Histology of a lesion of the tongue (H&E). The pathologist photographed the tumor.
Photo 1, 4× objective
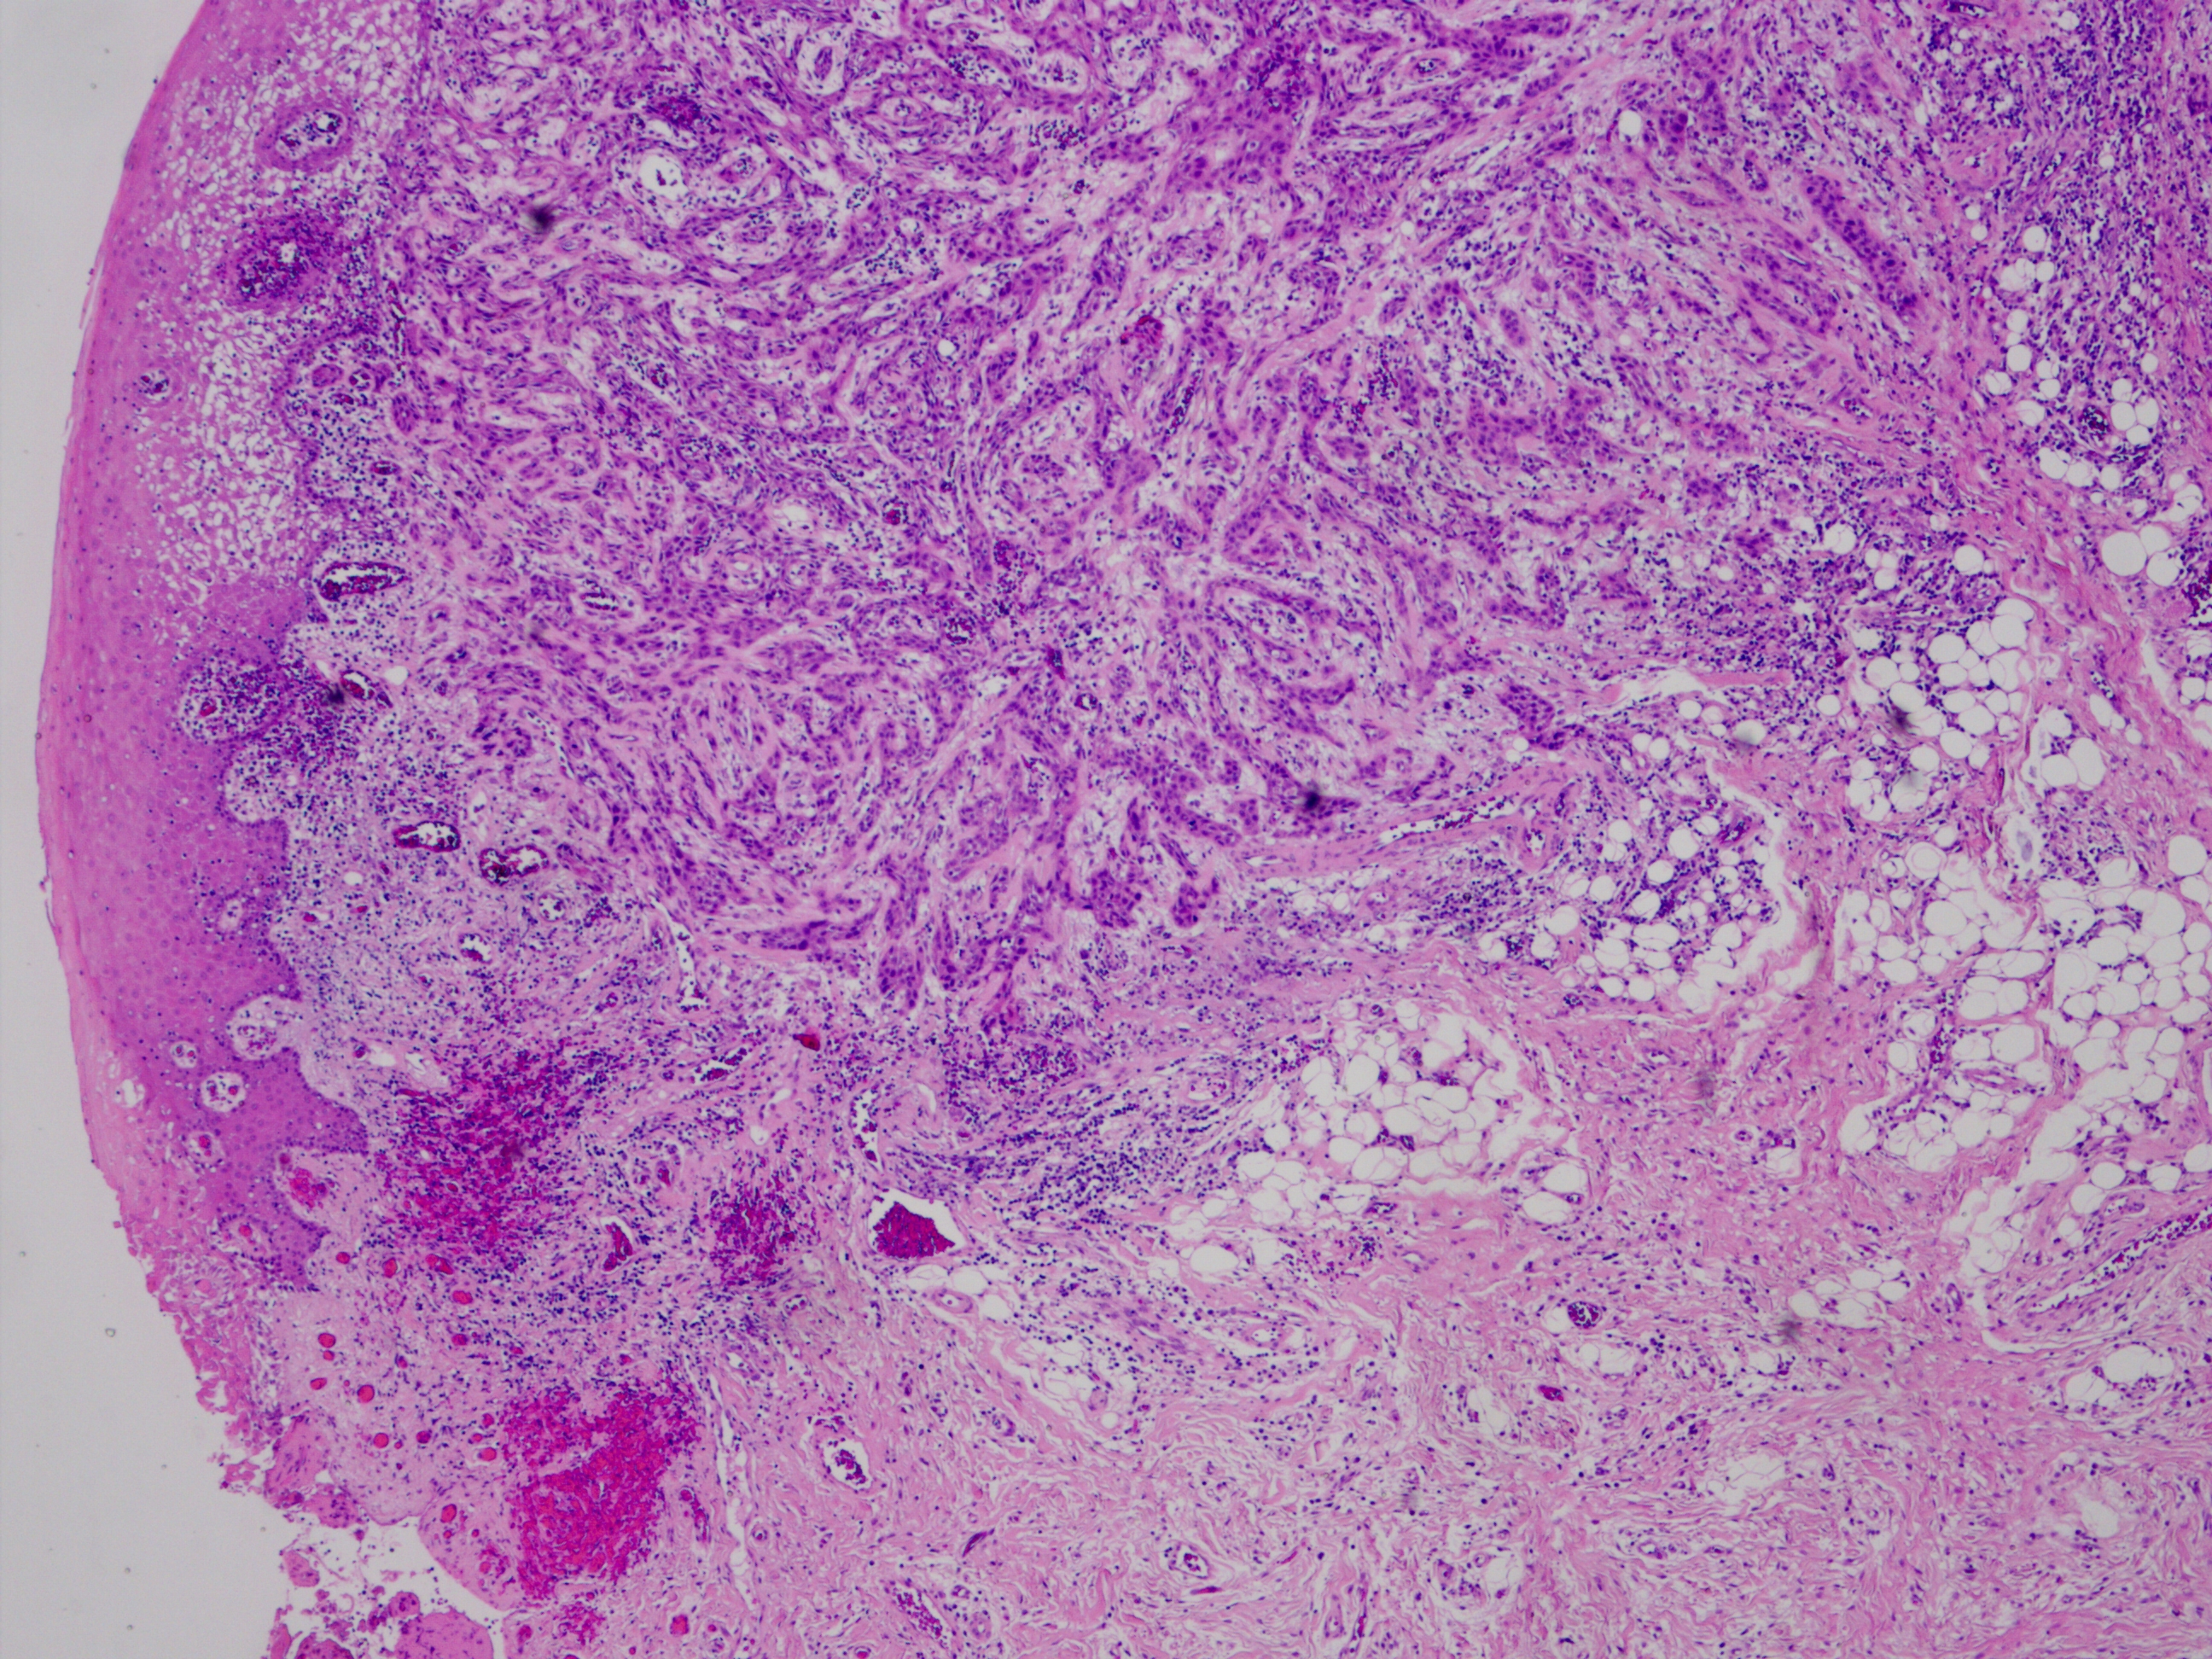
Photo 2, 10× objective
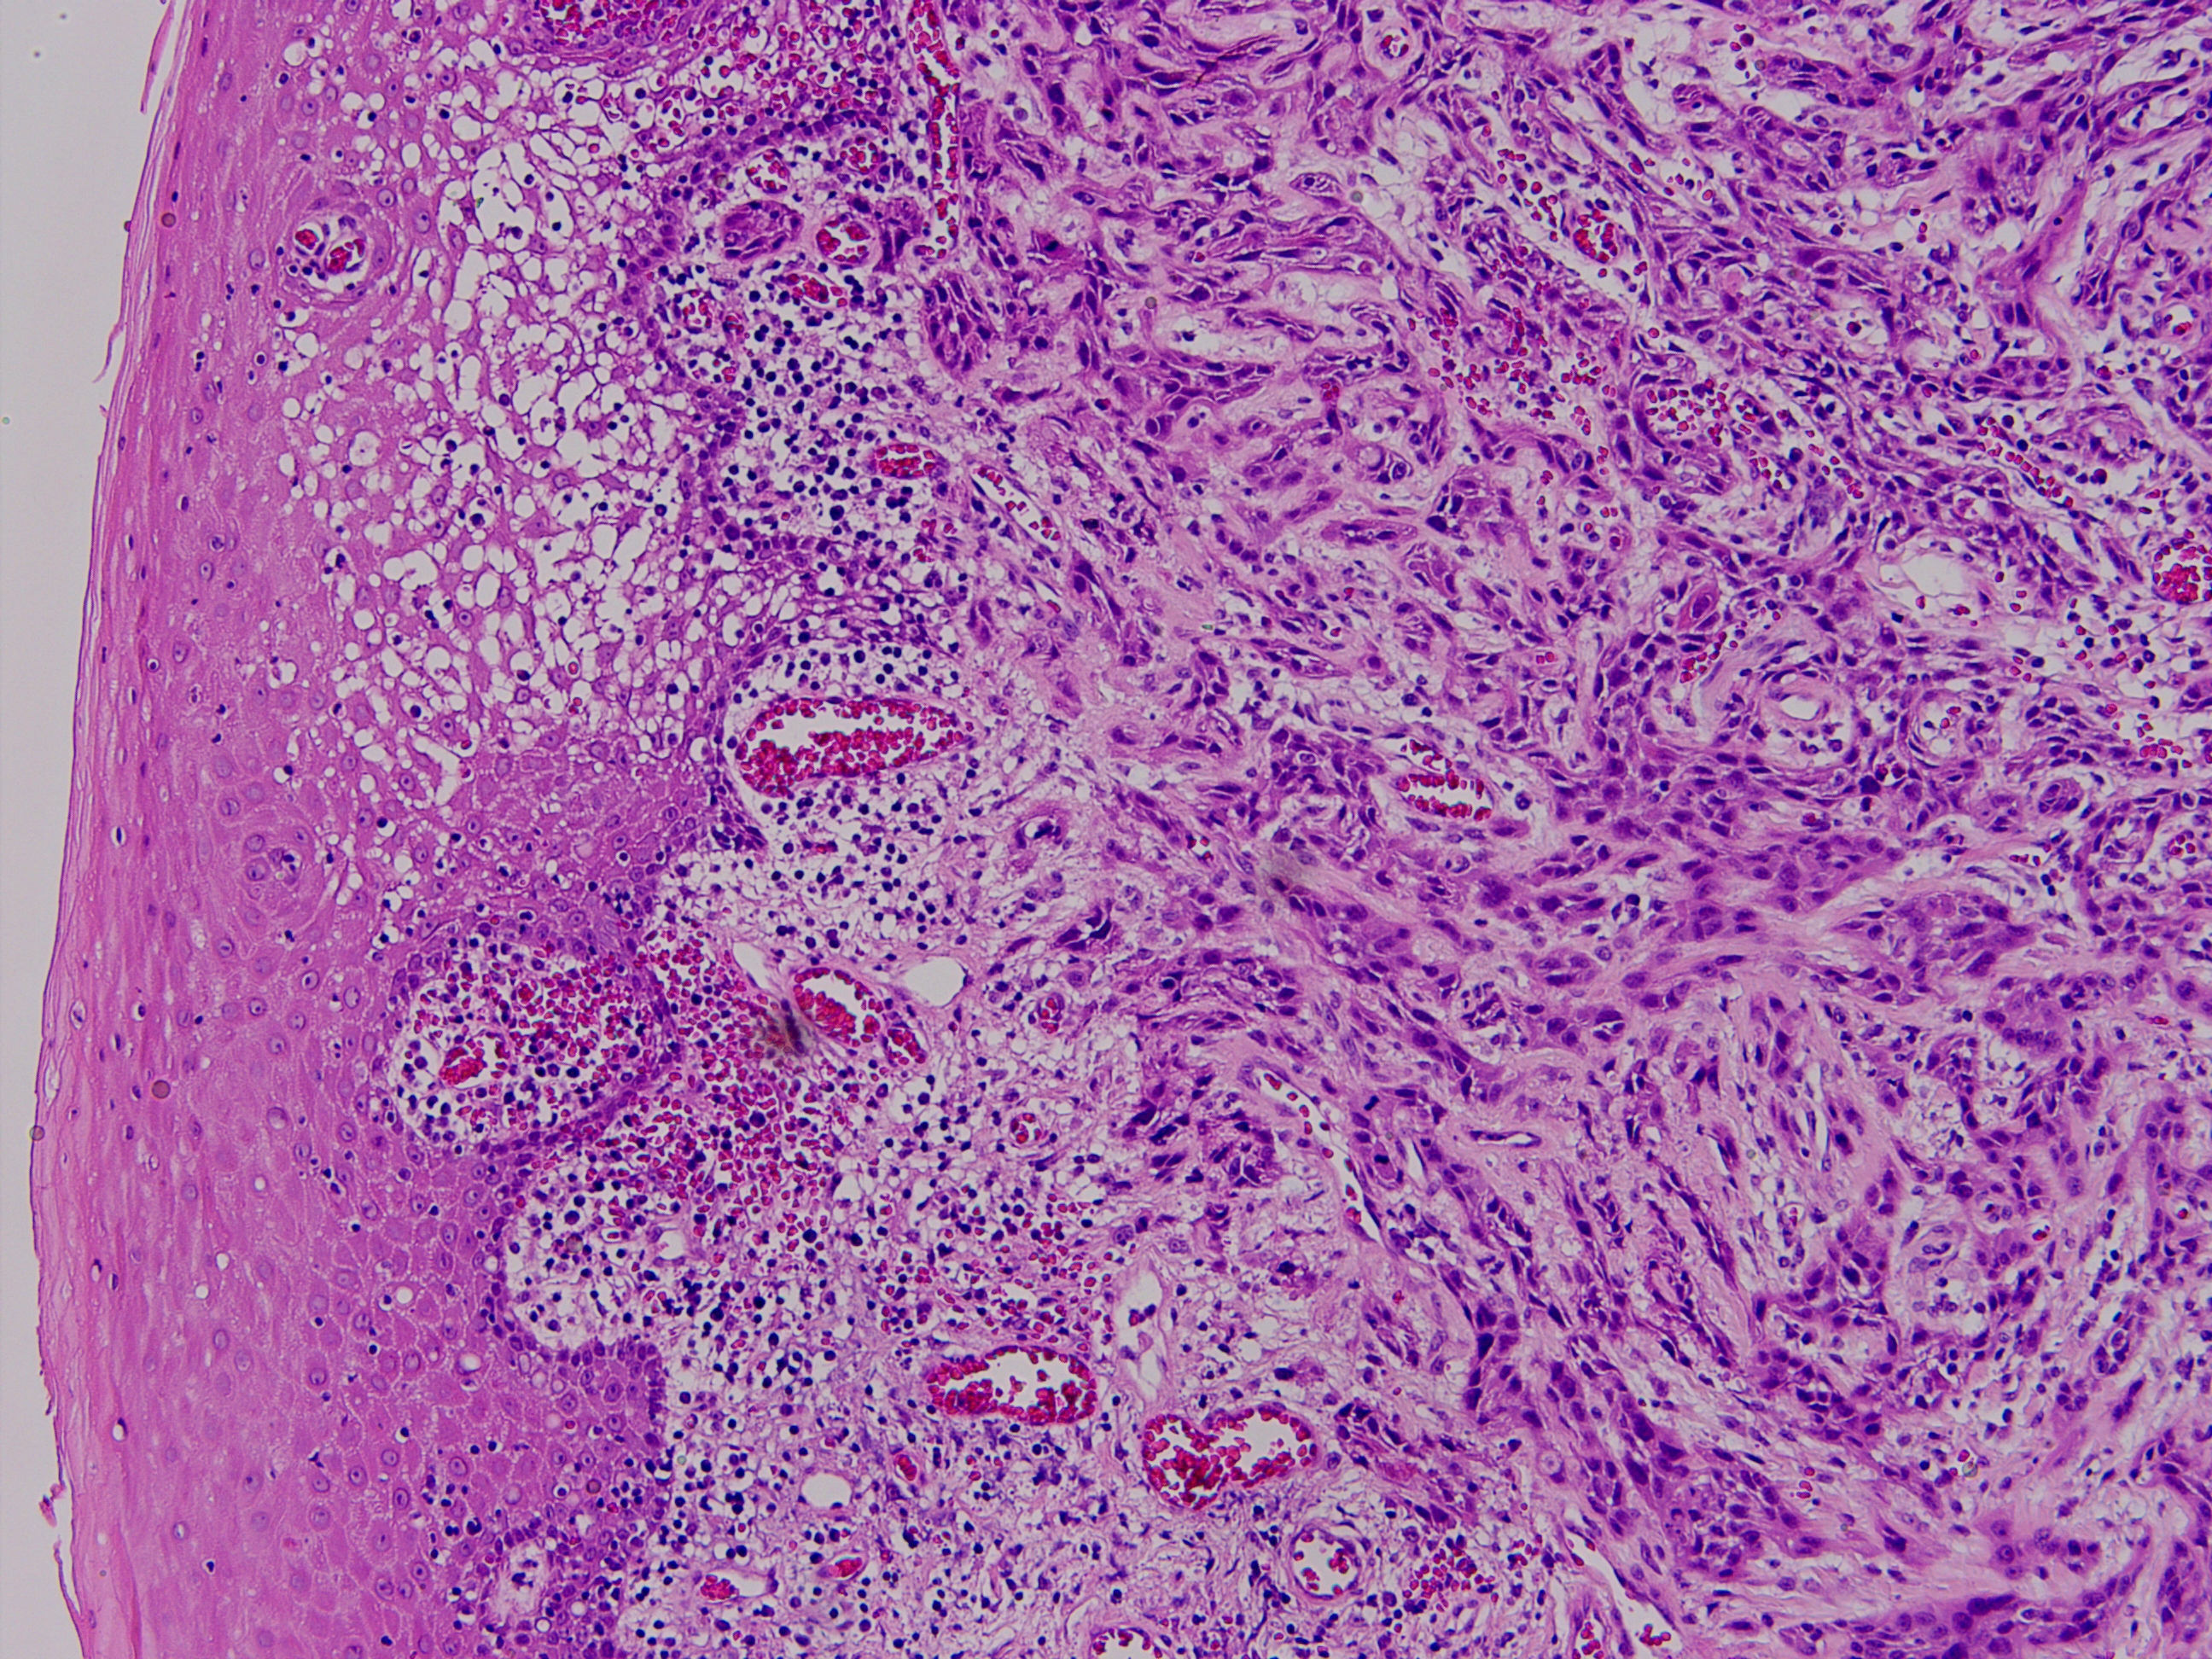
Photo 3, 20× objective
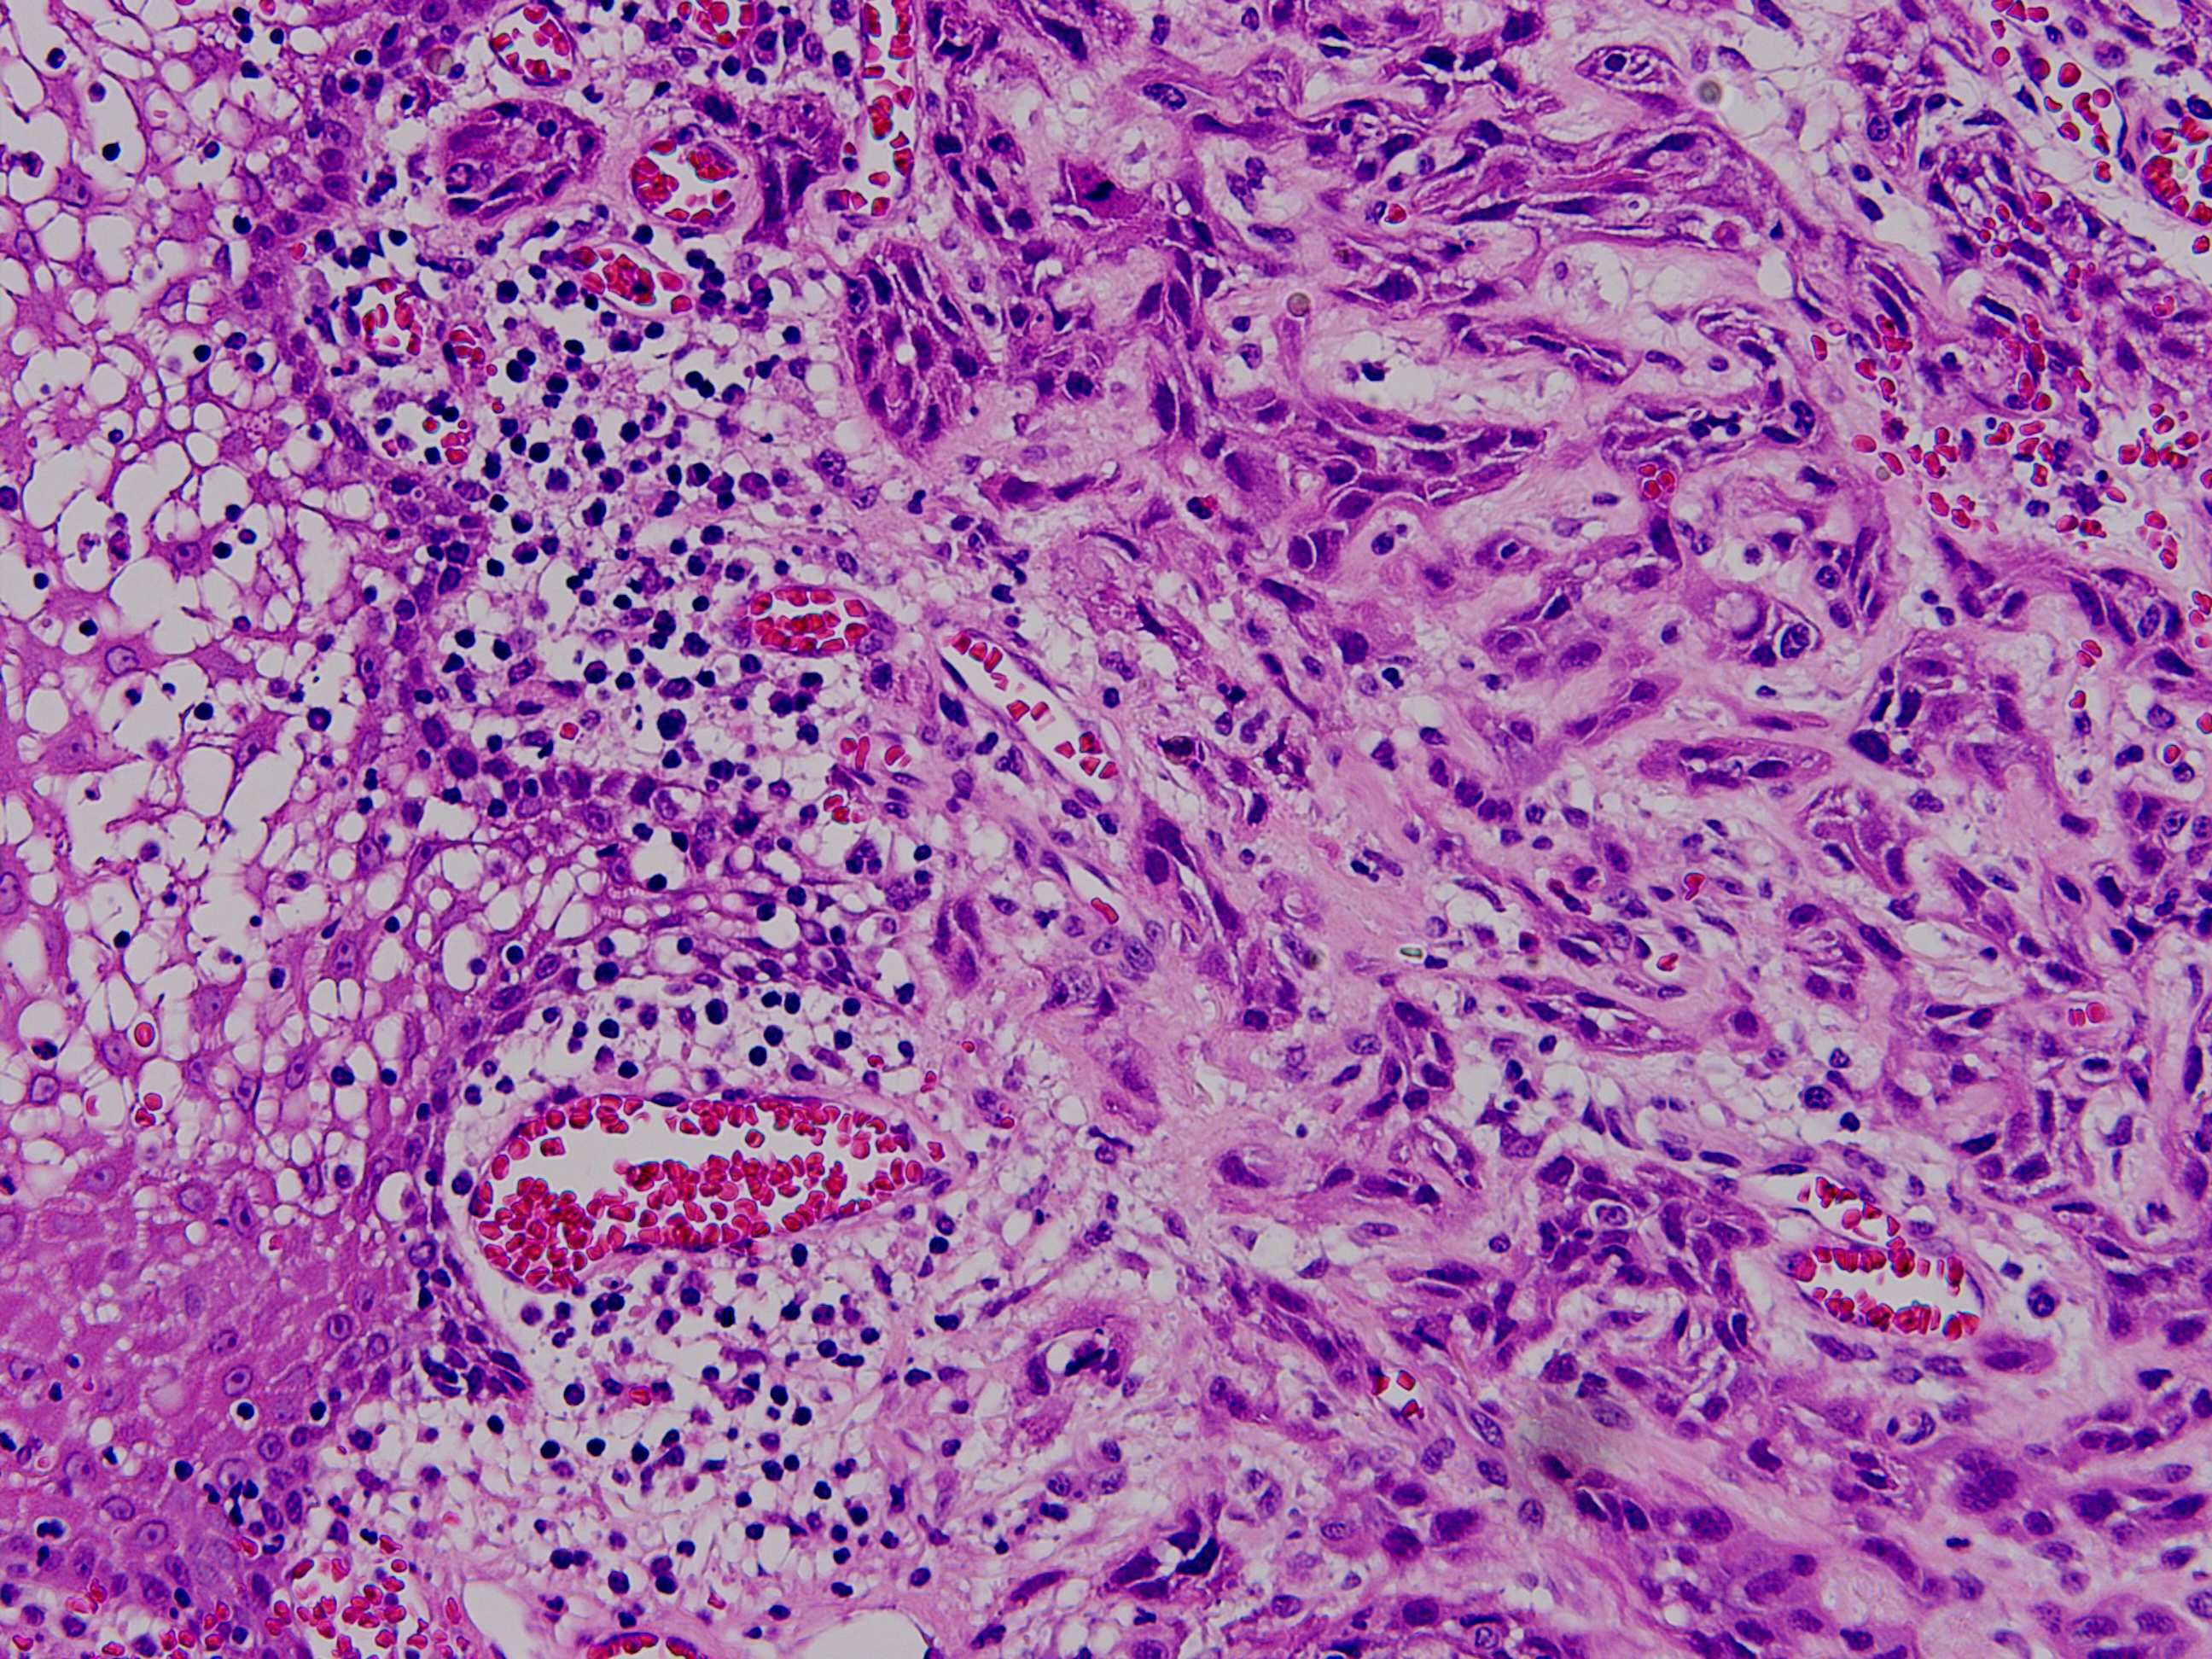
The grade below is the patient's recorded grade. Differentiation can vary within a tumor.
Diagnosis: squamous cell carcinoma
Tumor differentiation: poorly differentiated